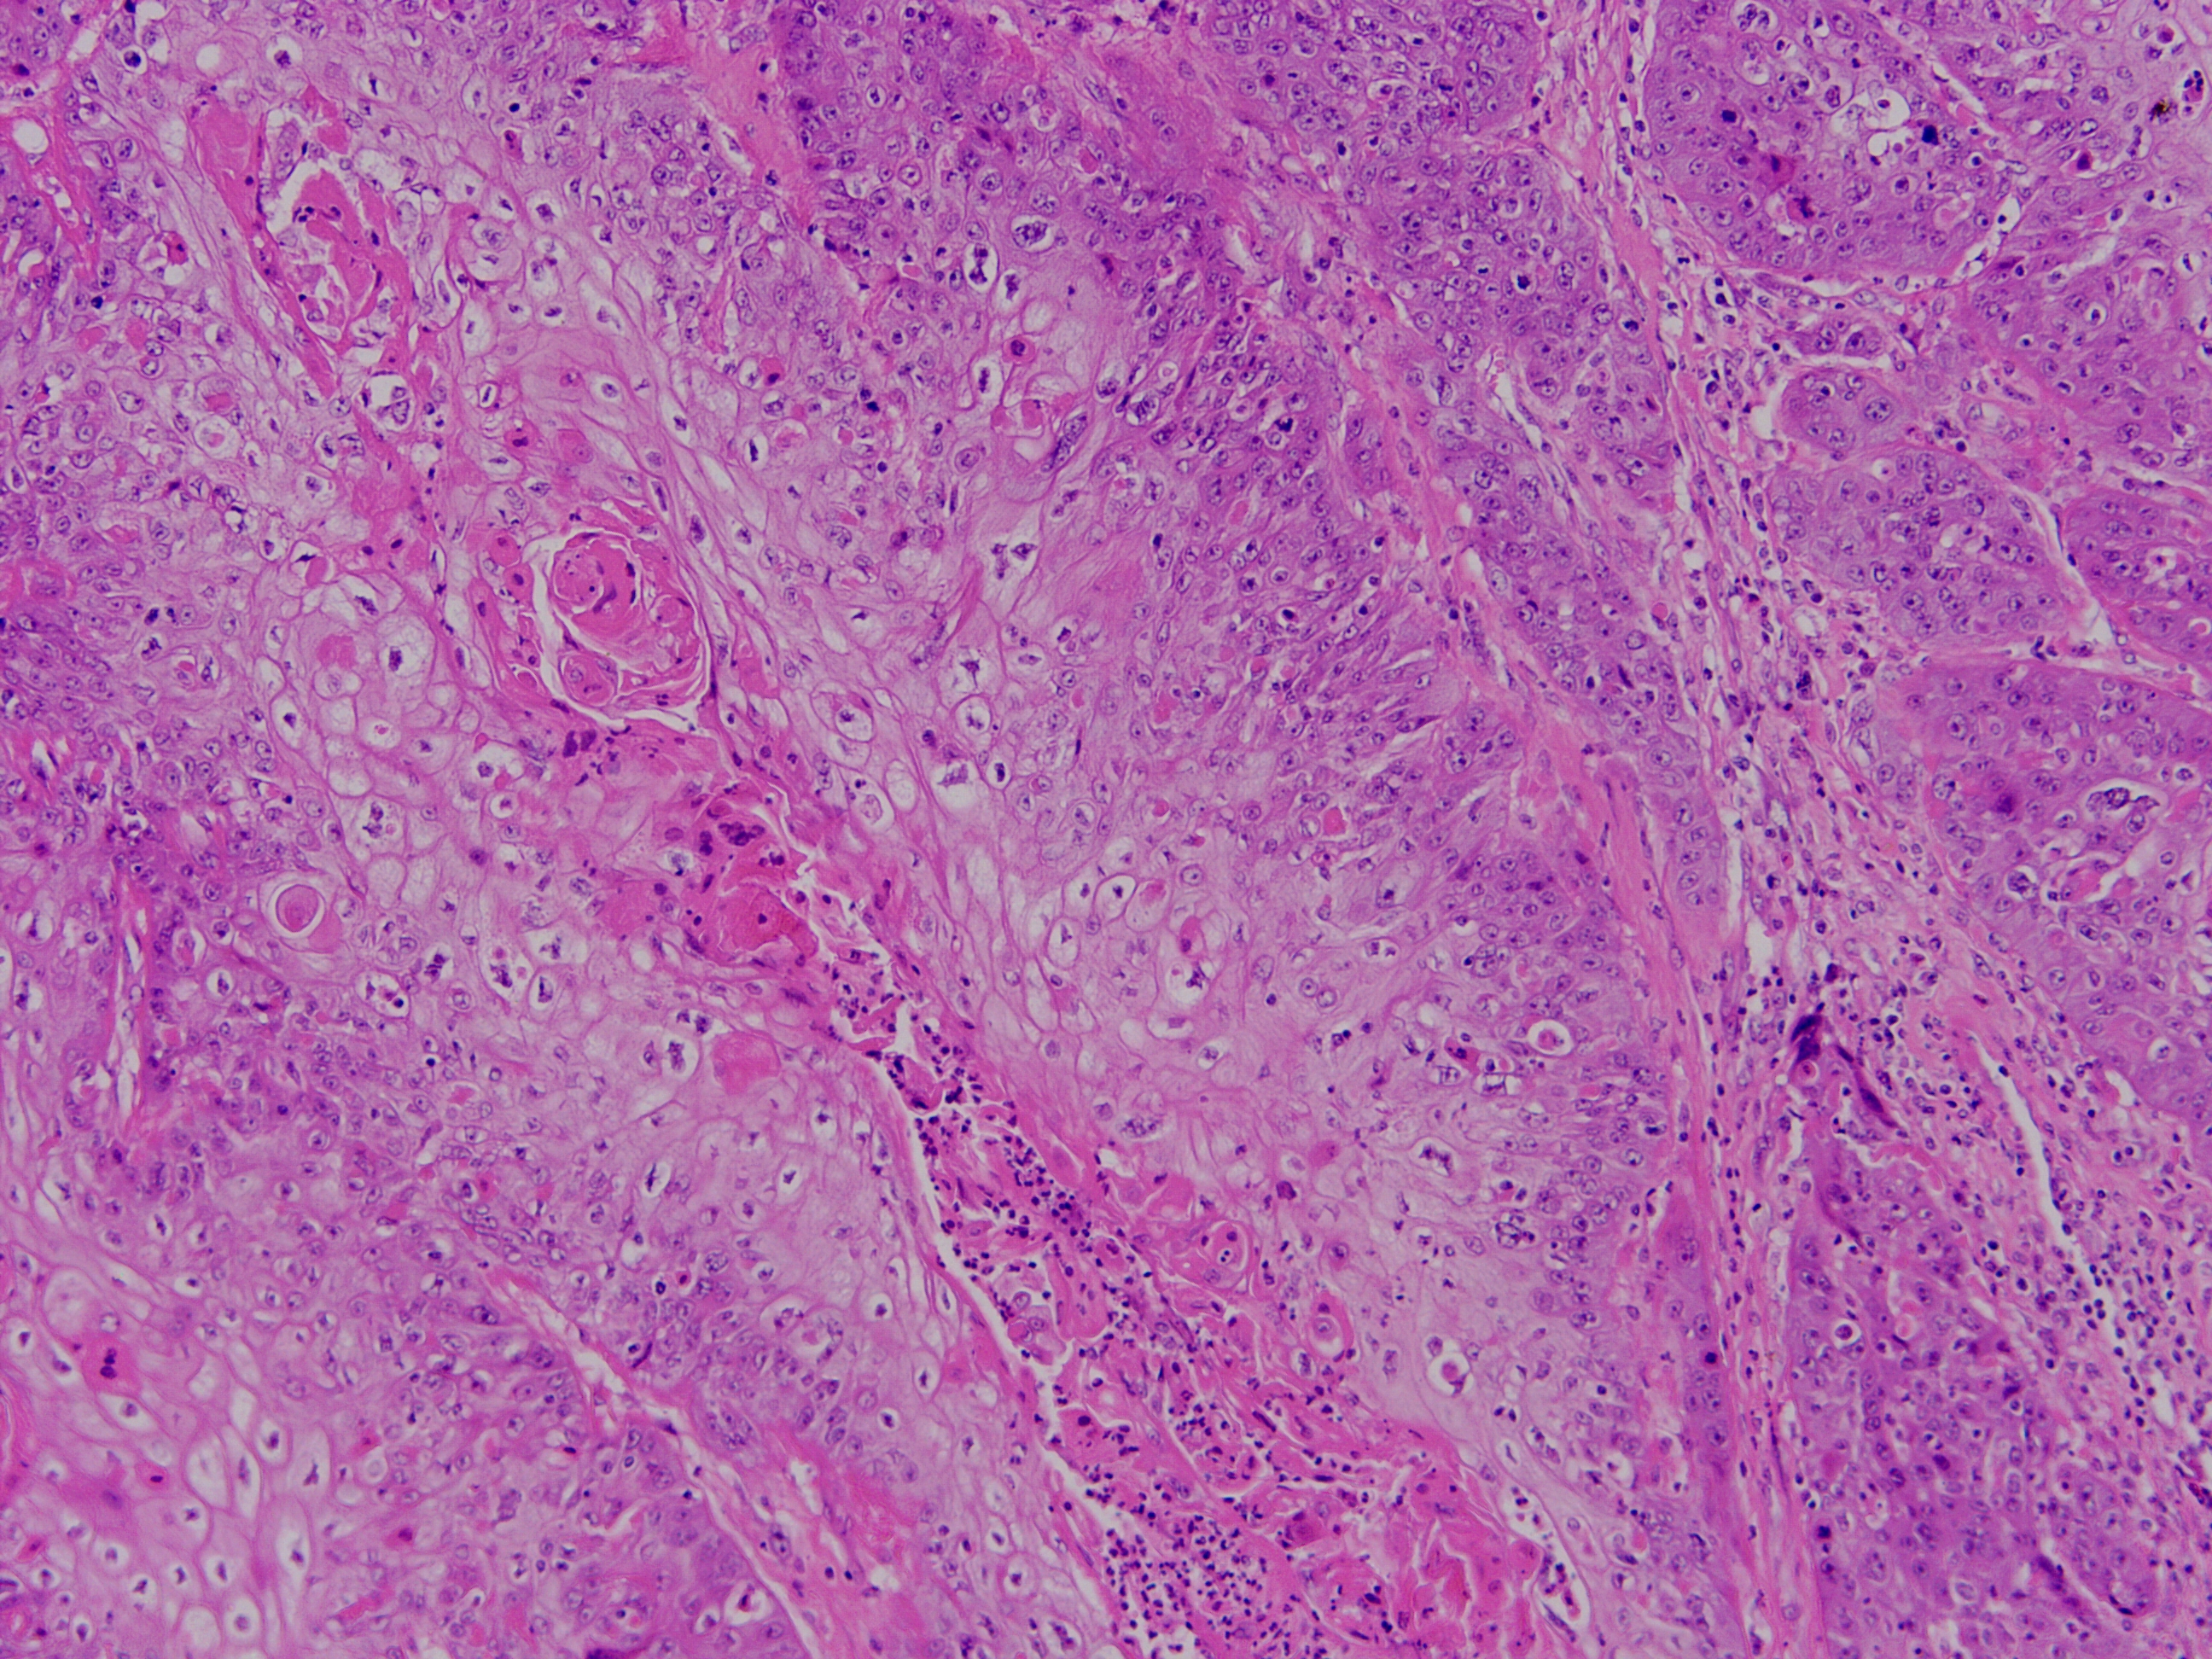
Image 1: H&E stain, original magnification x100.
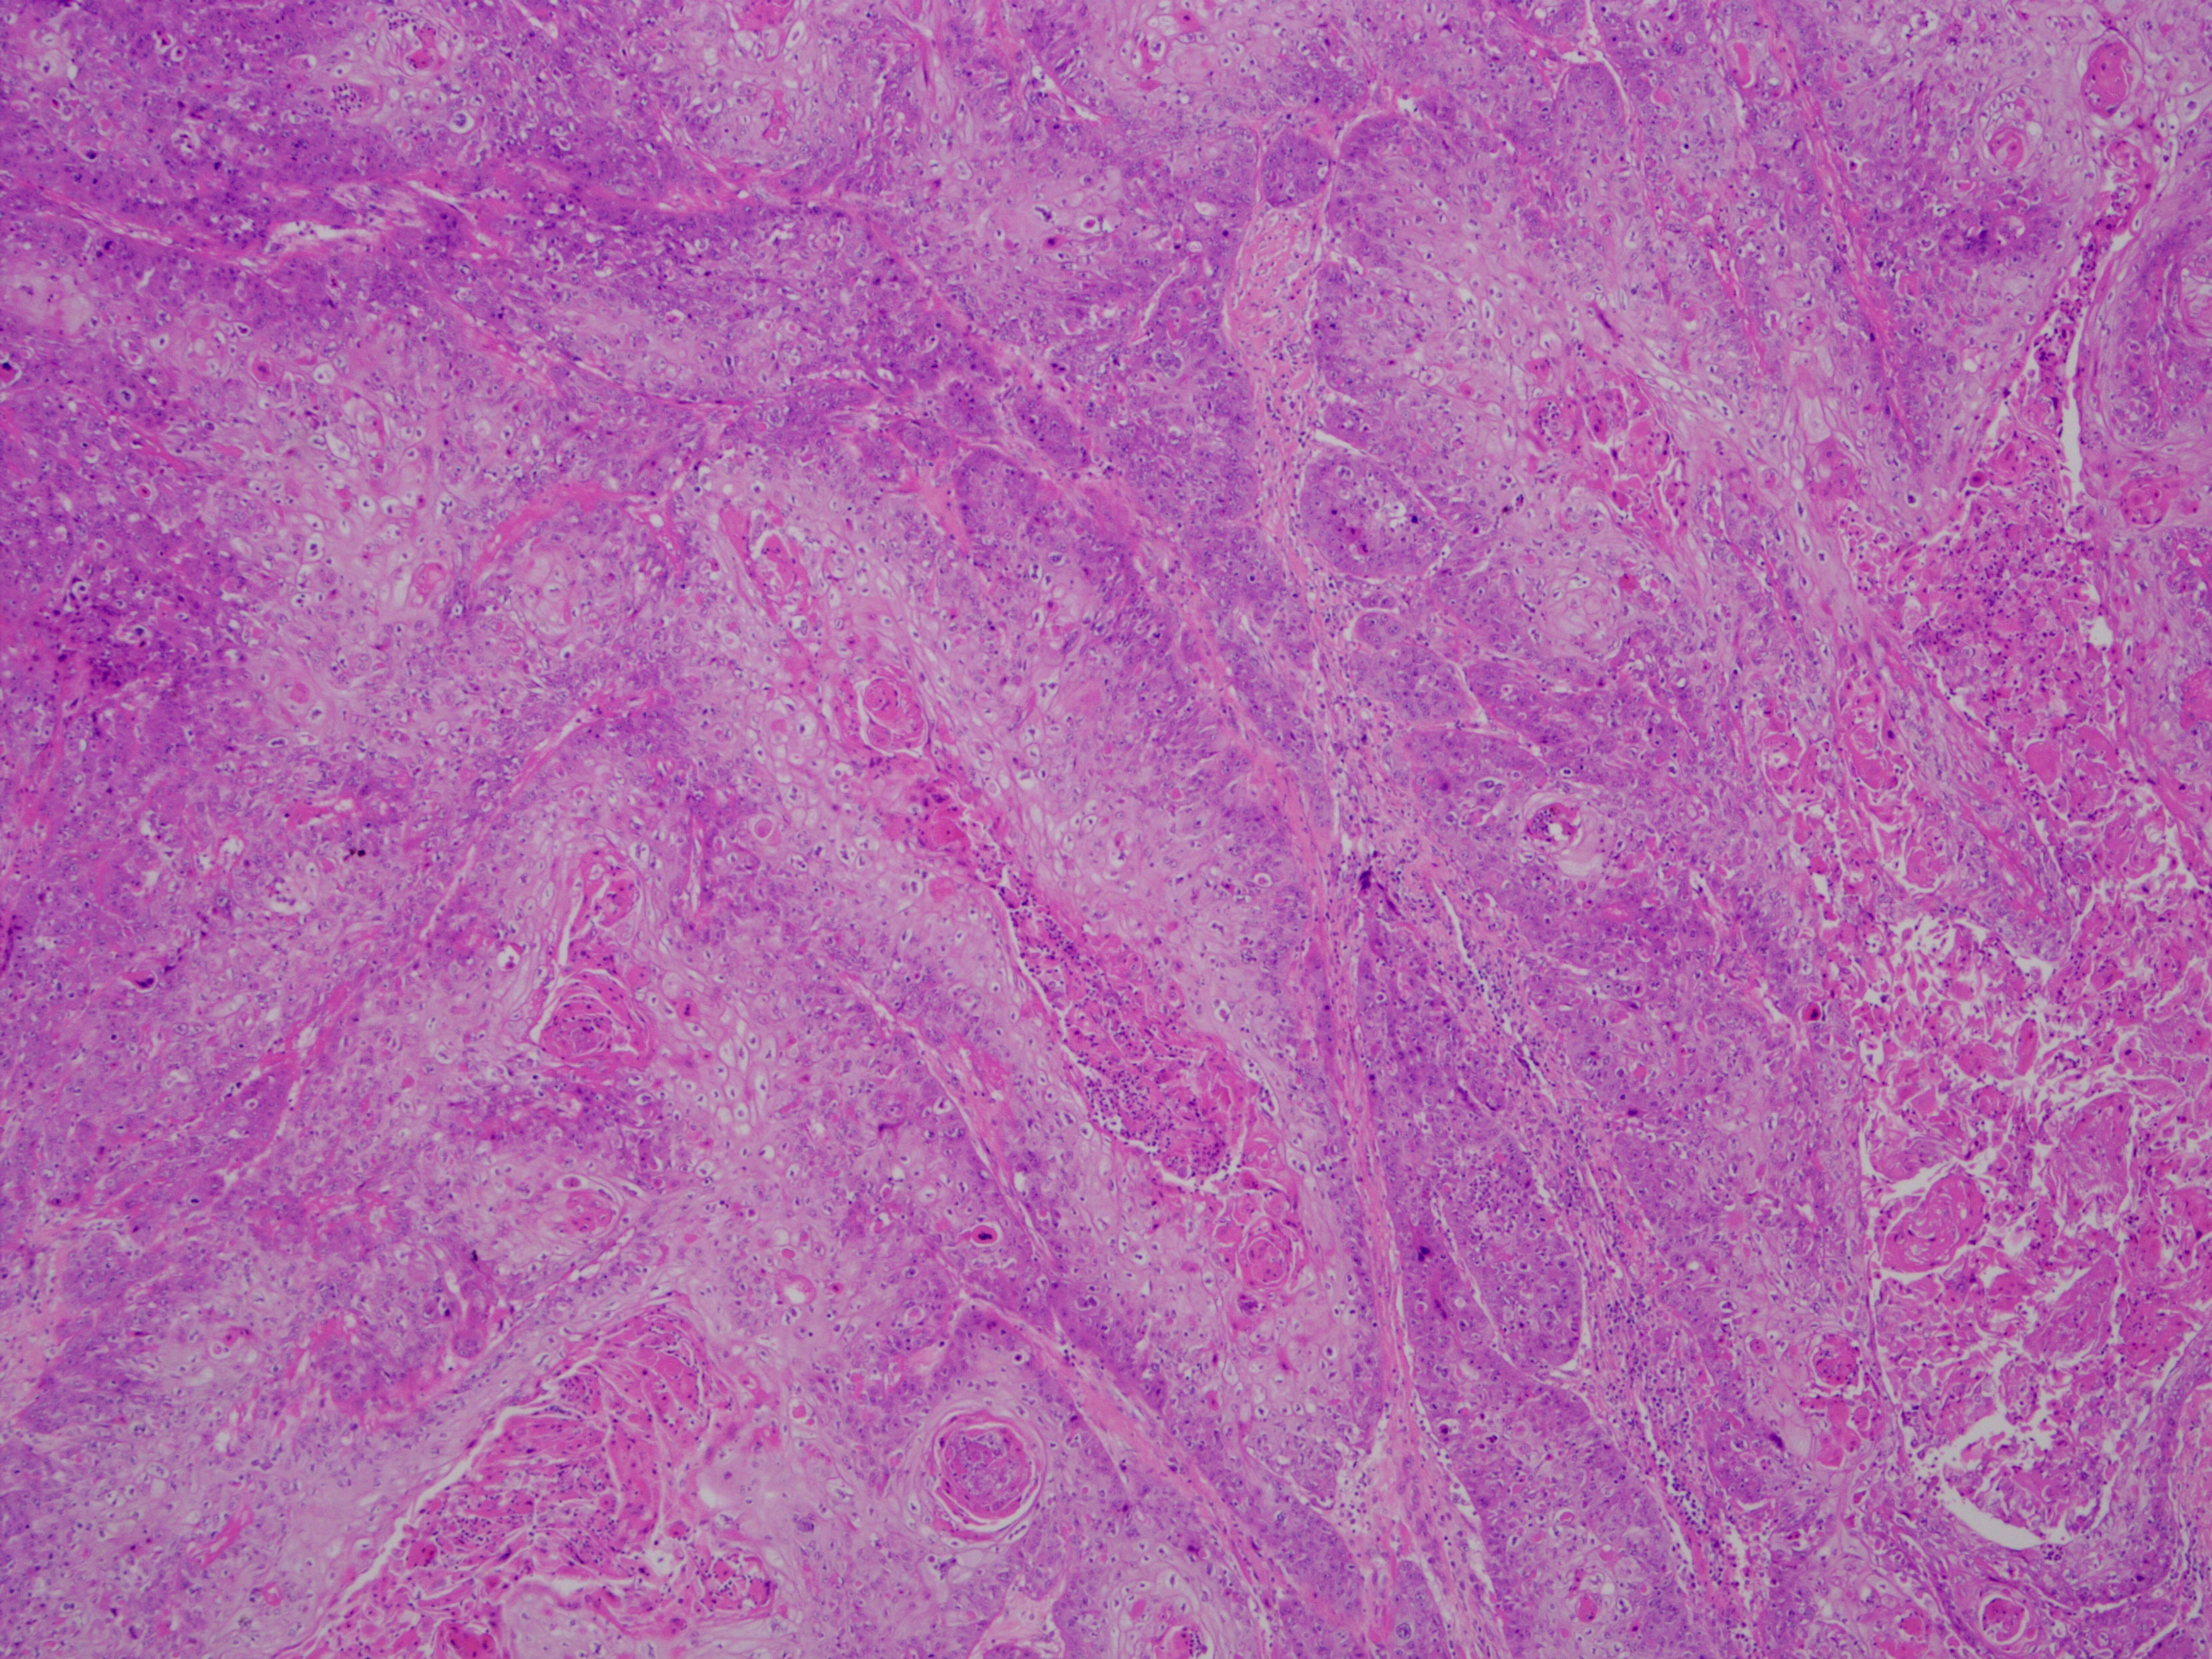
Image 2: H&E stain, original magnification x40.
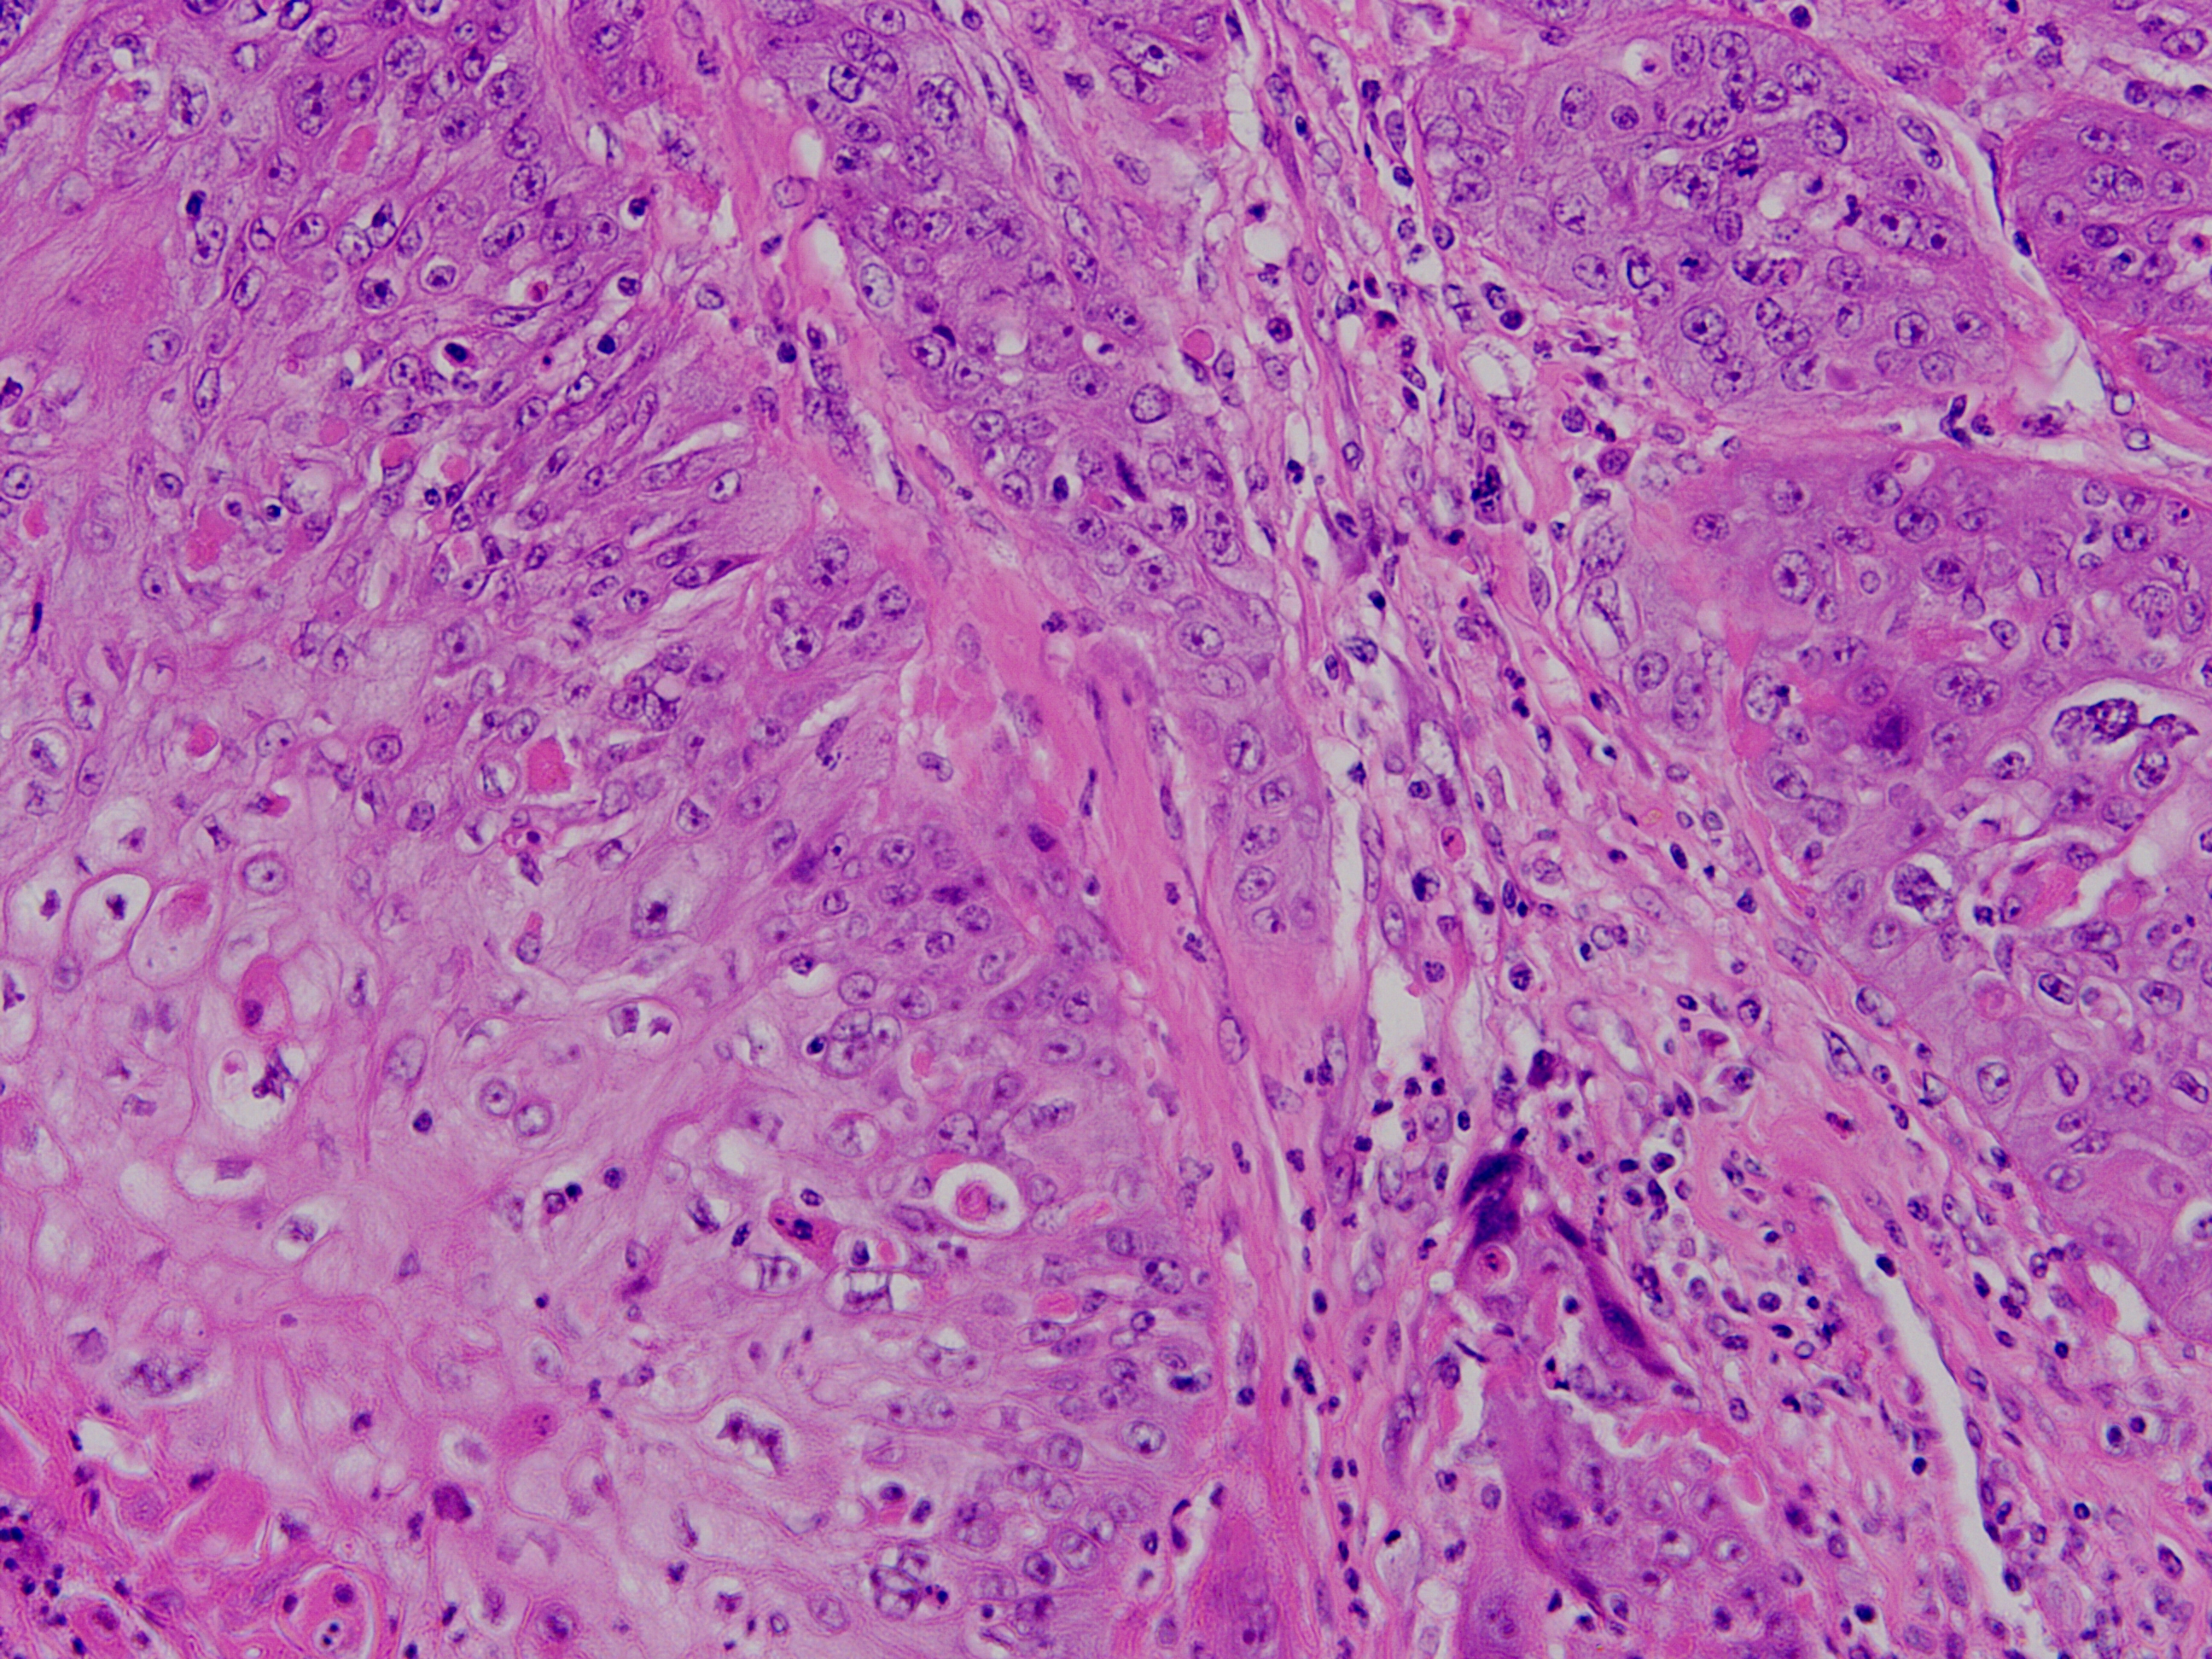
Image 3: H&E stain, original magnification x200.
Formalin-fixed, paraffin-embedded tissue from the gingiva or jaw, stained with H&E; three microscope photos from the tumor core.
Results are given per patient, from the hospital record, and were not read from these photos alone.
The diagnosis is squamous cell carcinoma, moderately differentiated. There is no record of perineural invasion (PNI), intravascular tumor emboli or lymph node metastasis. The record gives the surgical margin as clear of tumor.